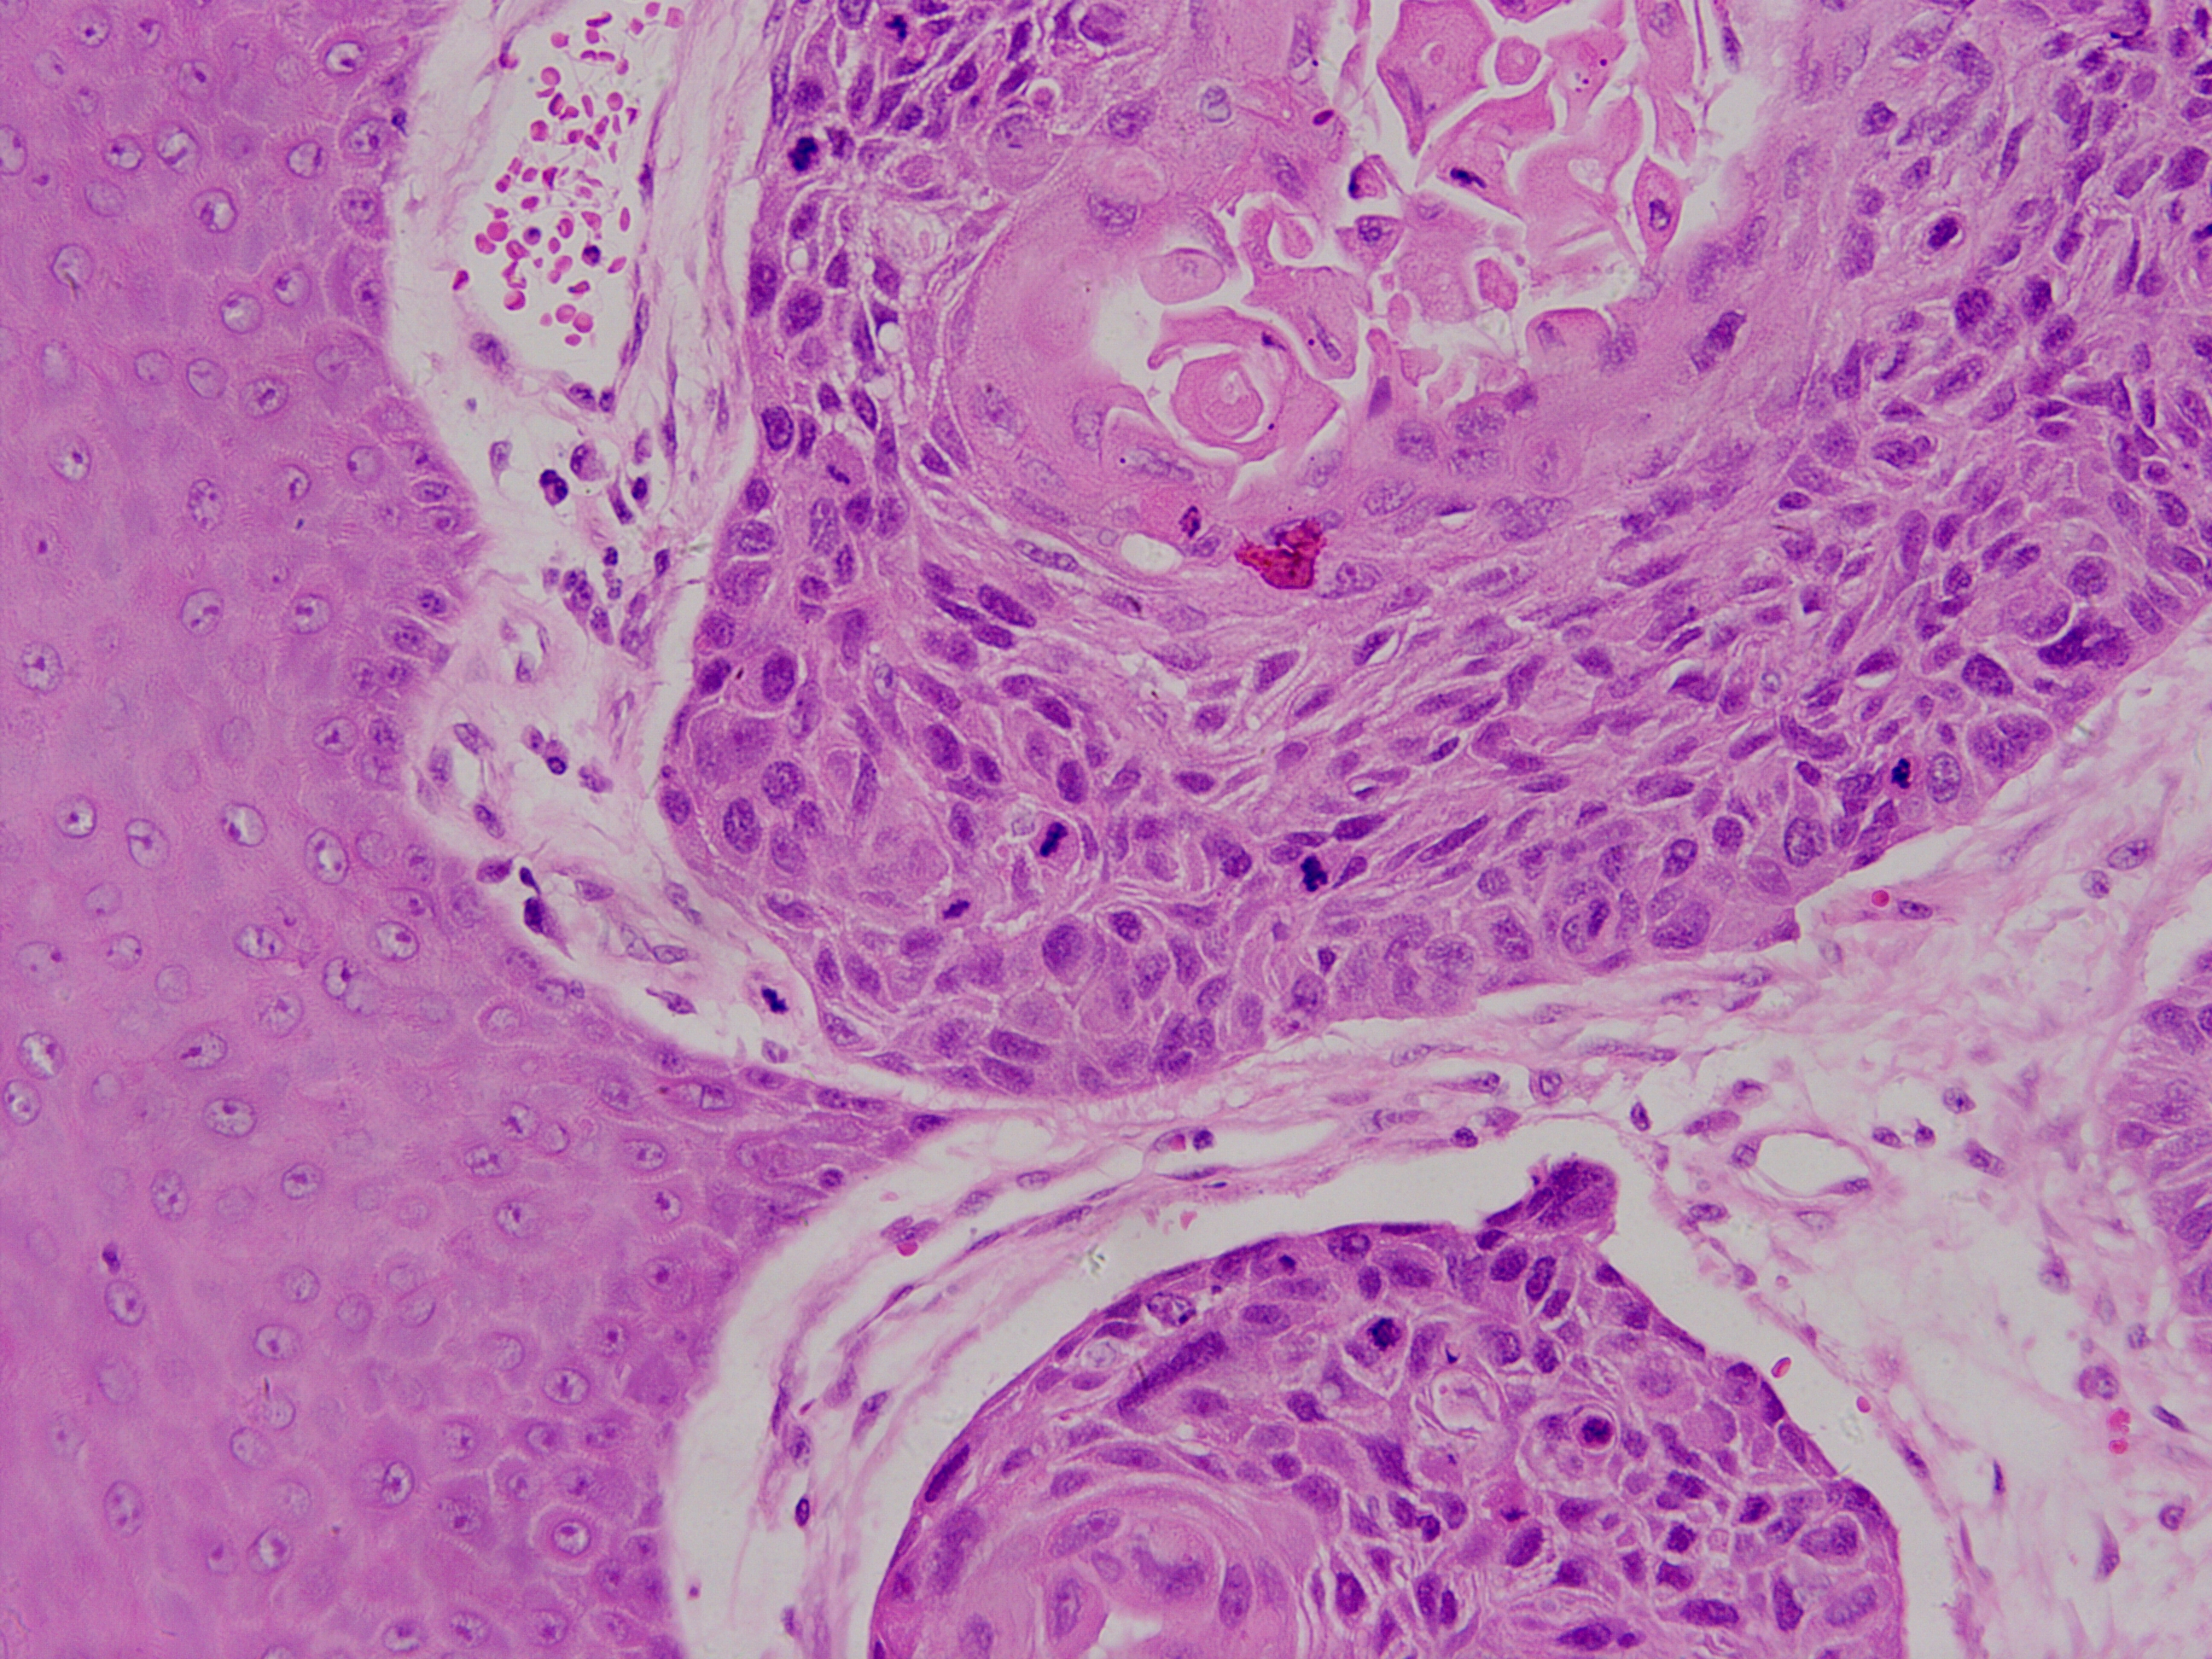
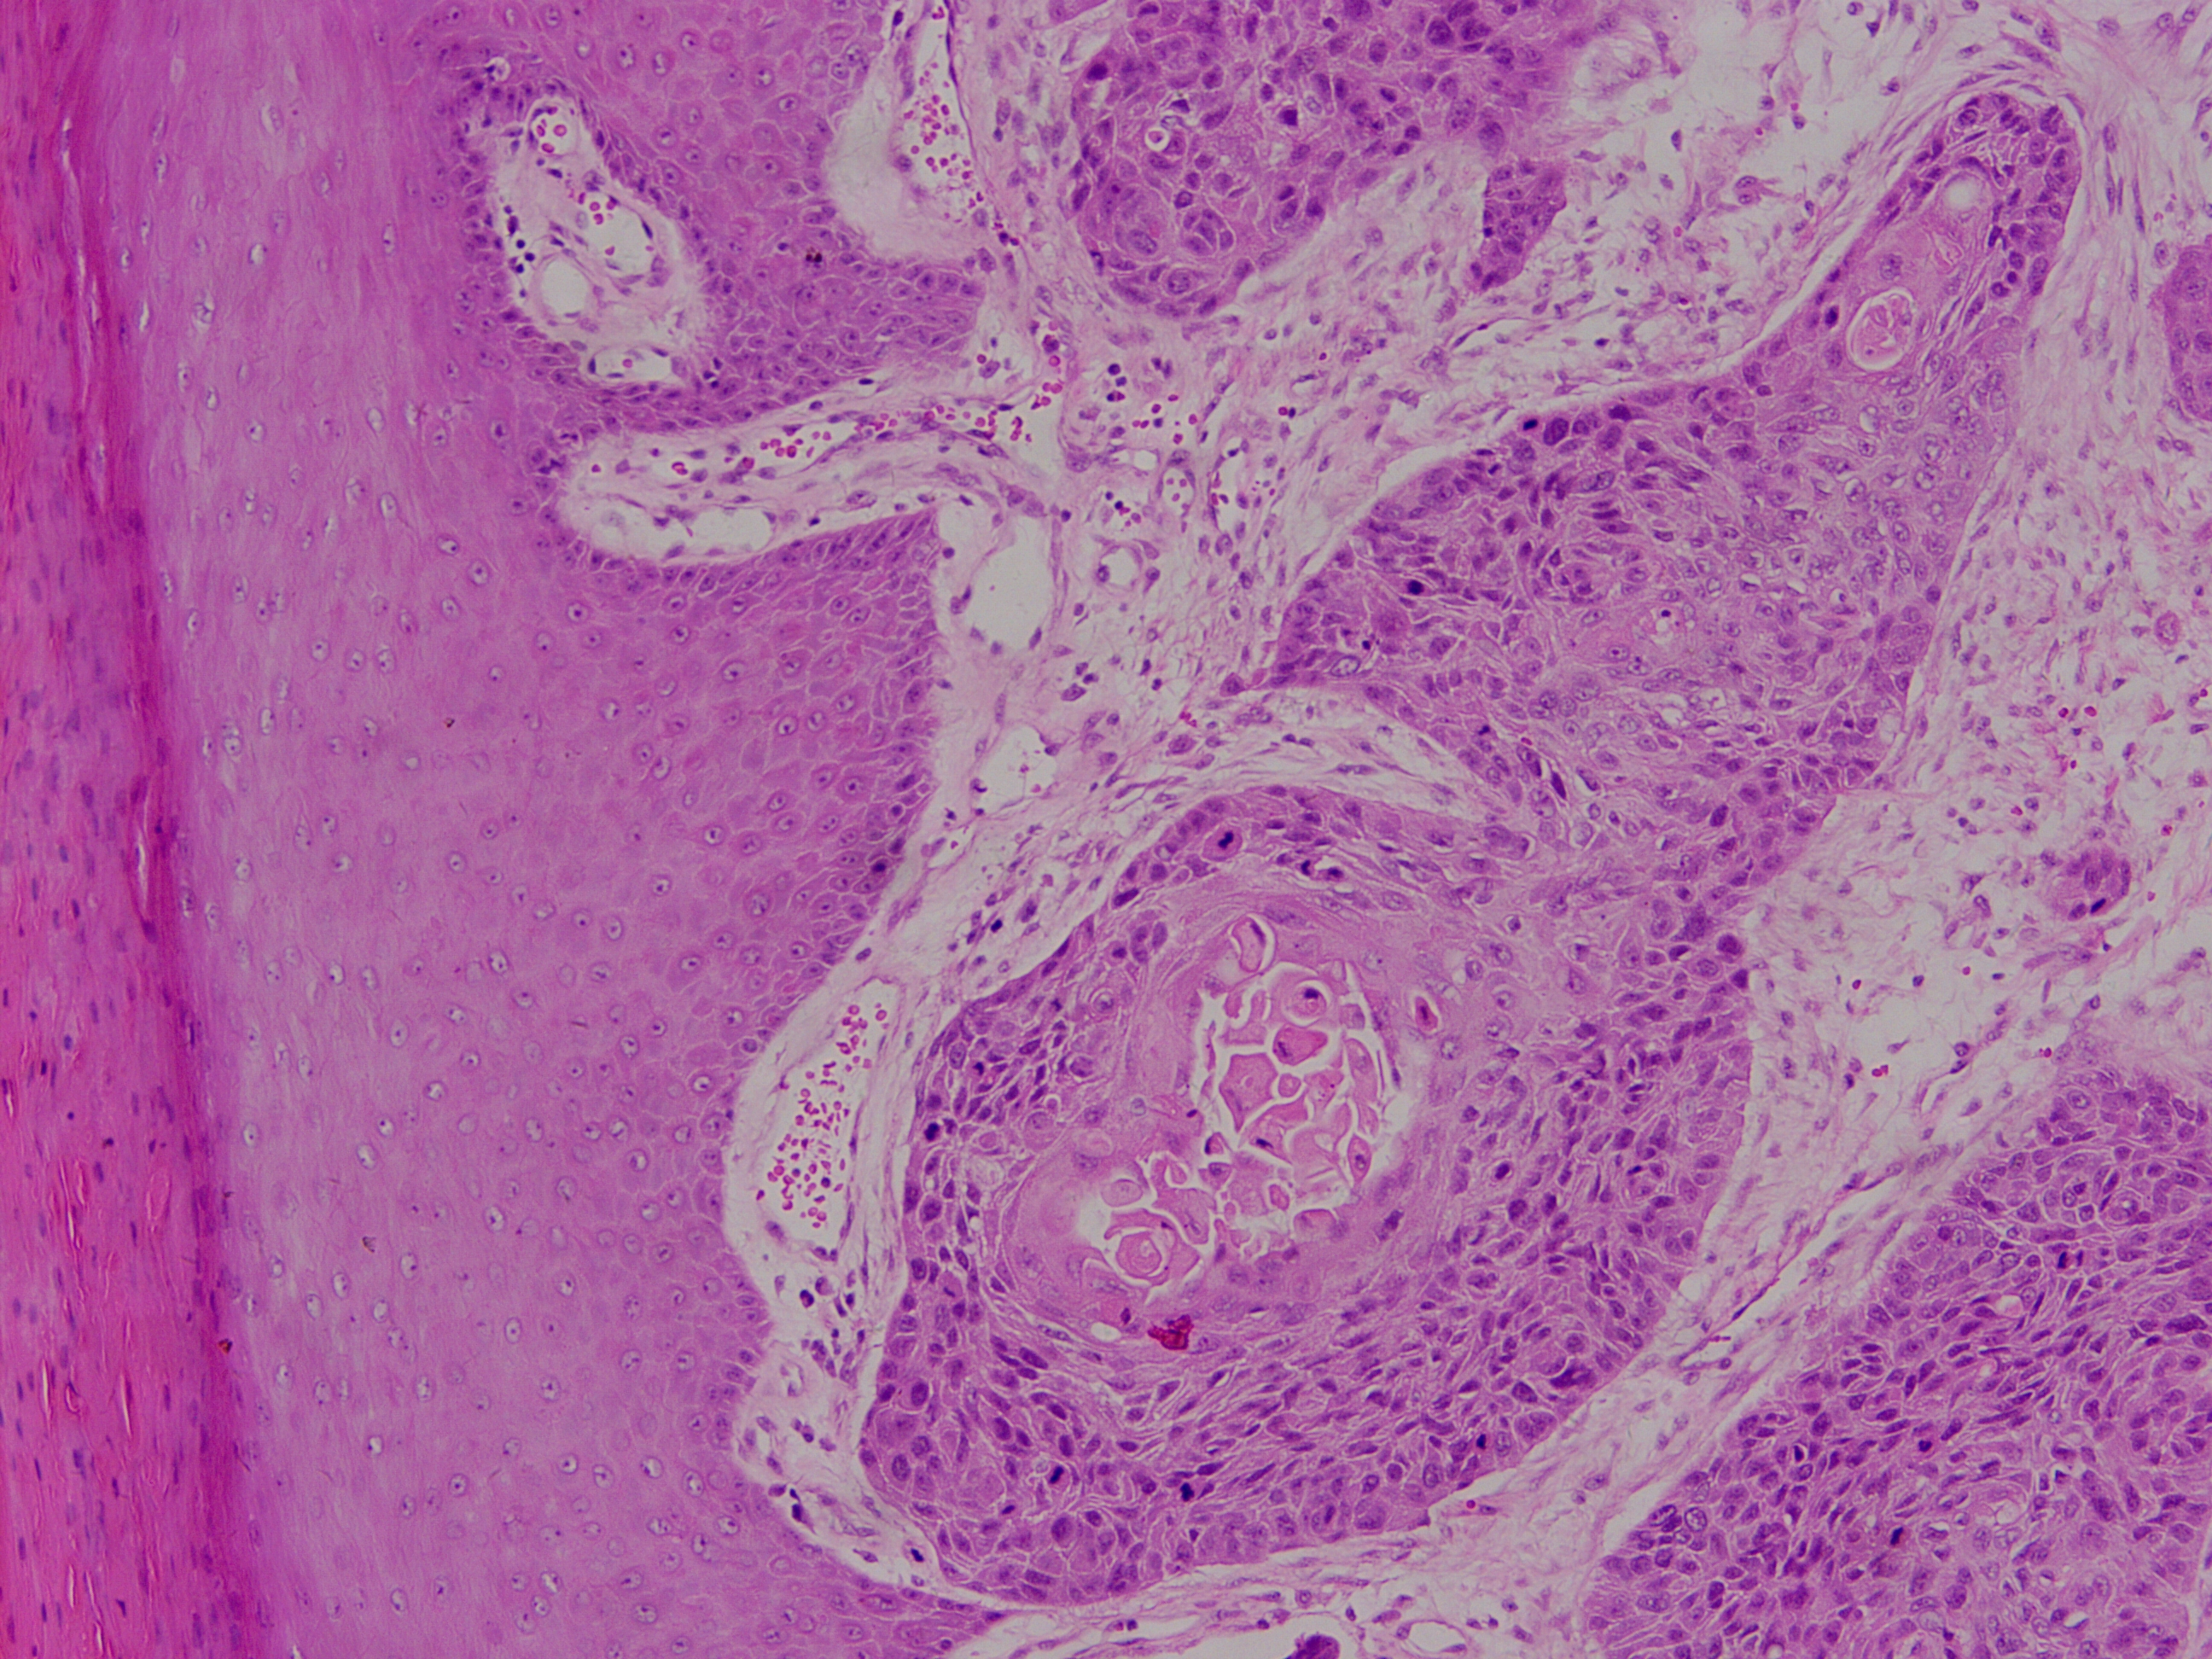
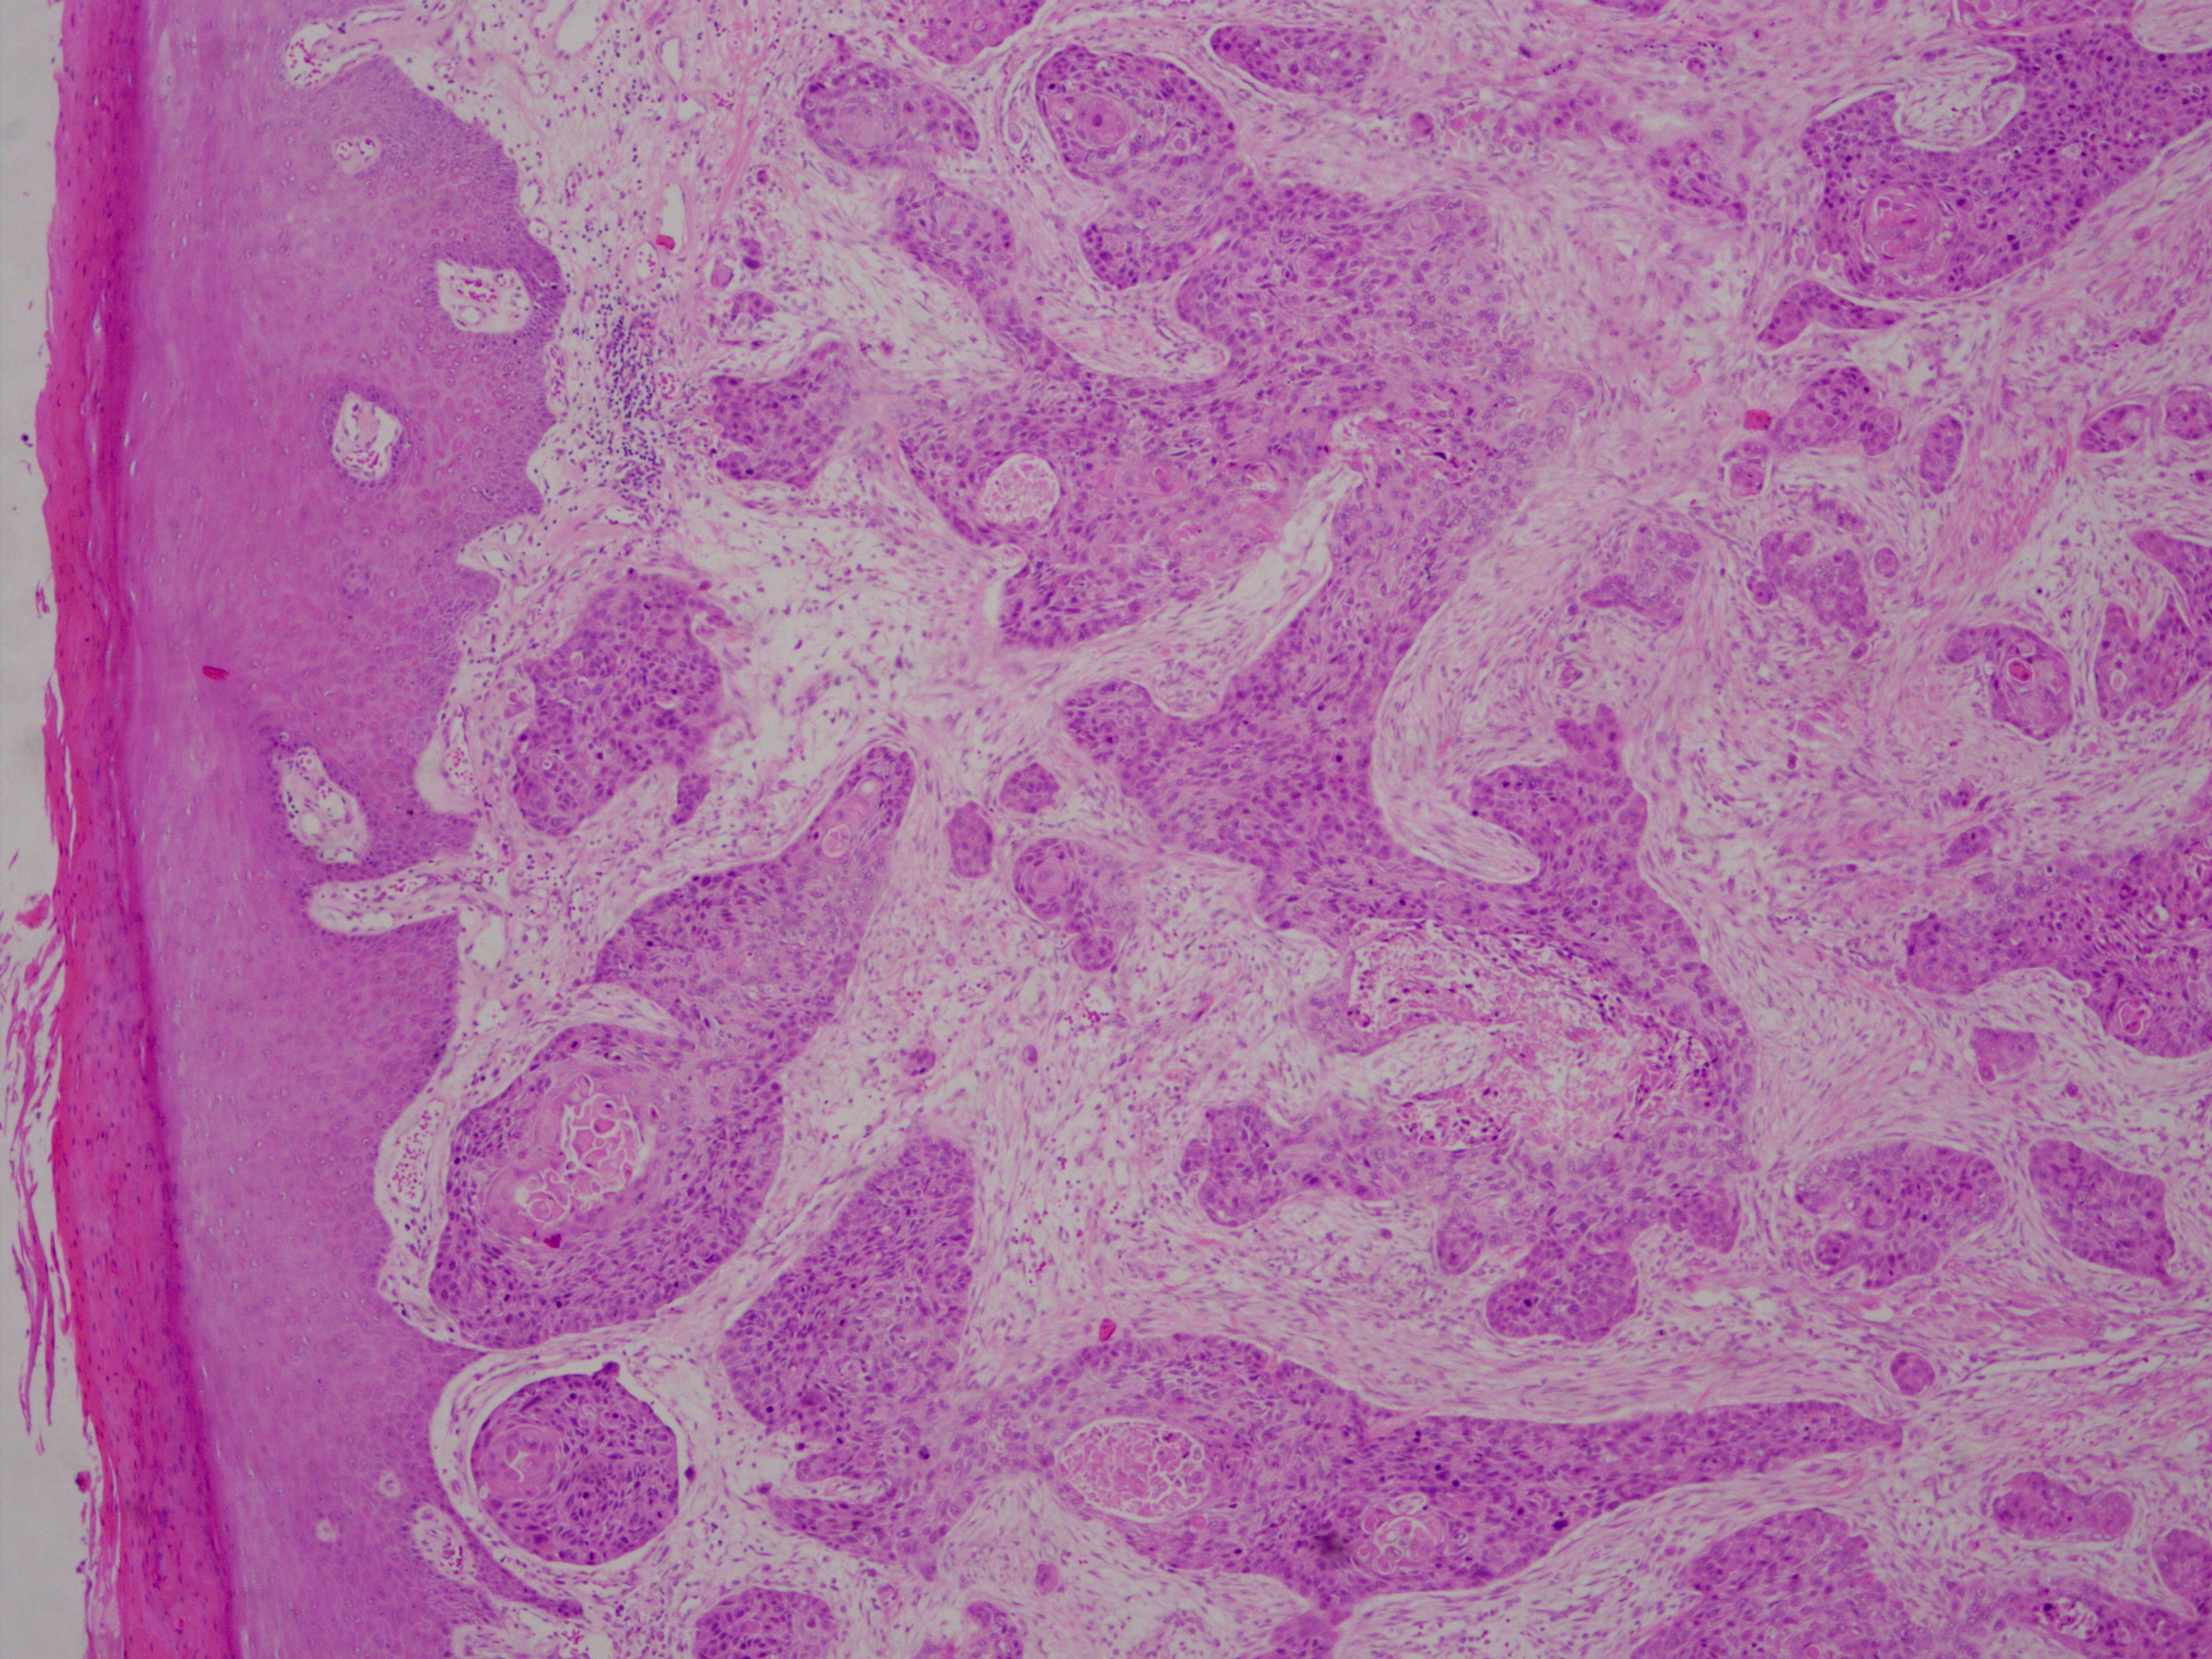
Light microscopy, hematoxylin and eosin stain, tissue from the tongue. In view is the lesion at original magnifications of x200, x100 and x40, in that order.
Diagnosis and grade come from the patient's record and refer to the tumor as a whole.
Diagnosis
Moderately differentiated squamous cell carcinoma of the tongue.